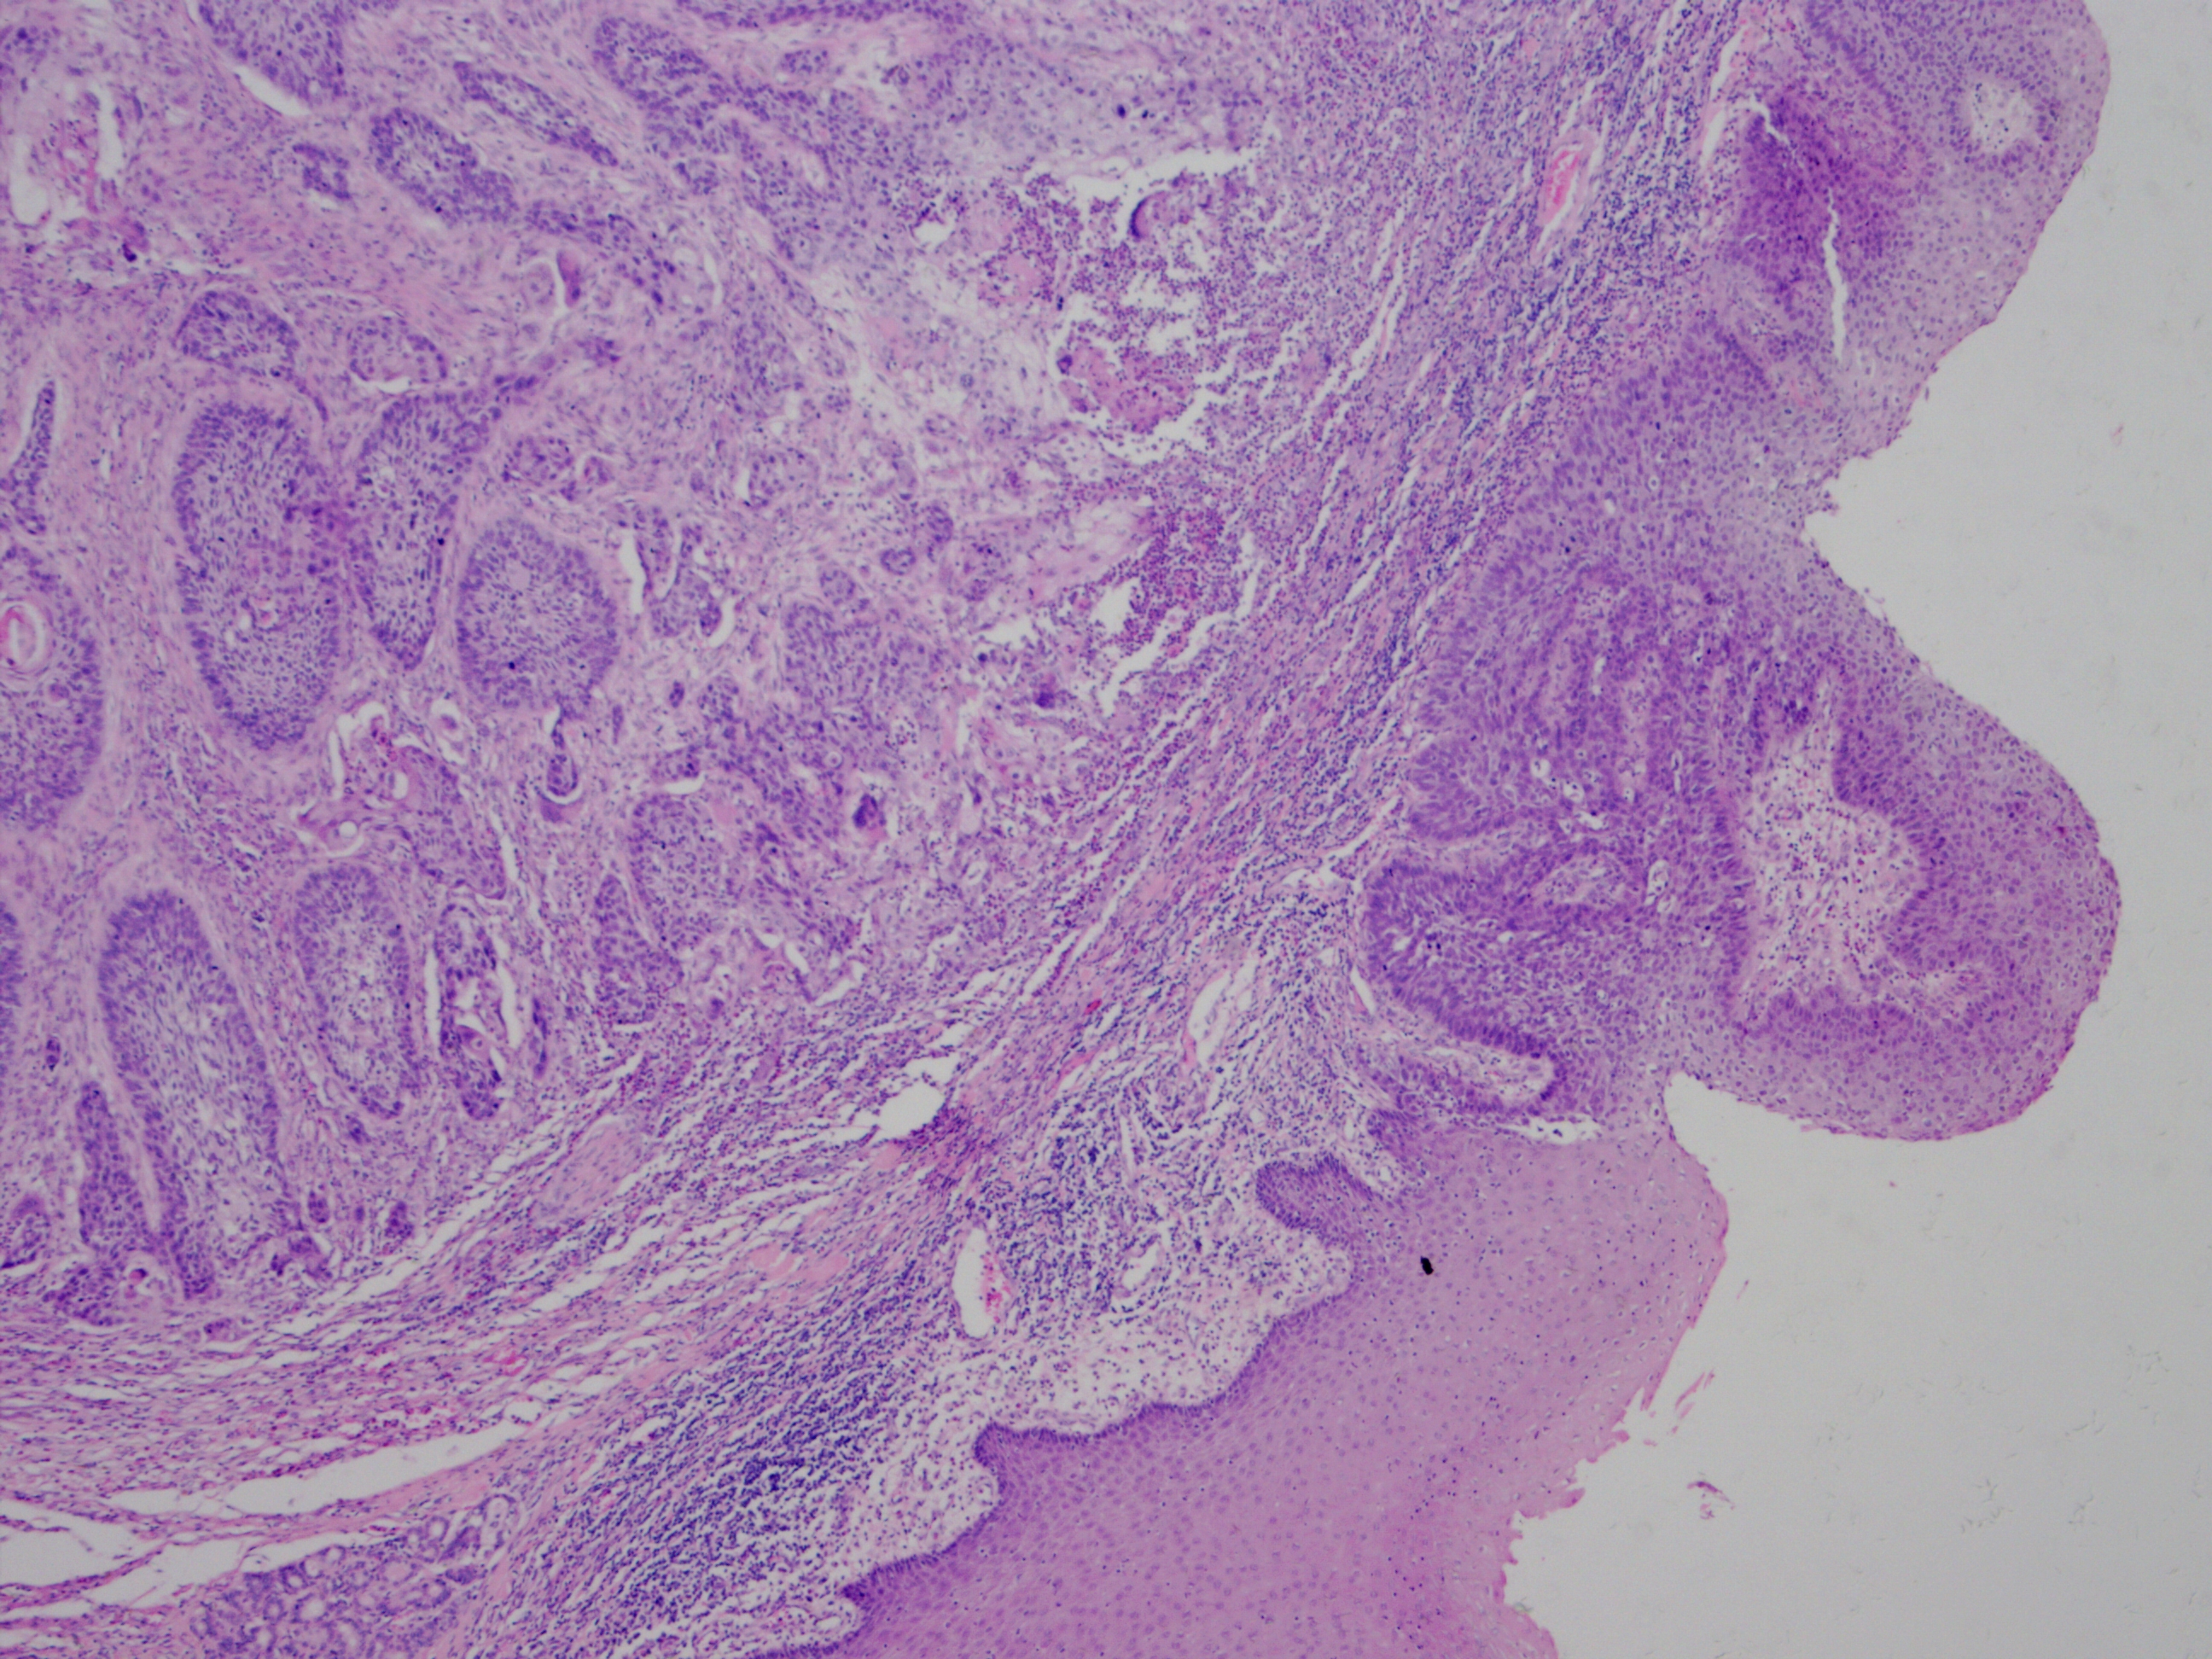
Figure 1. H&E, total magnification 40×.
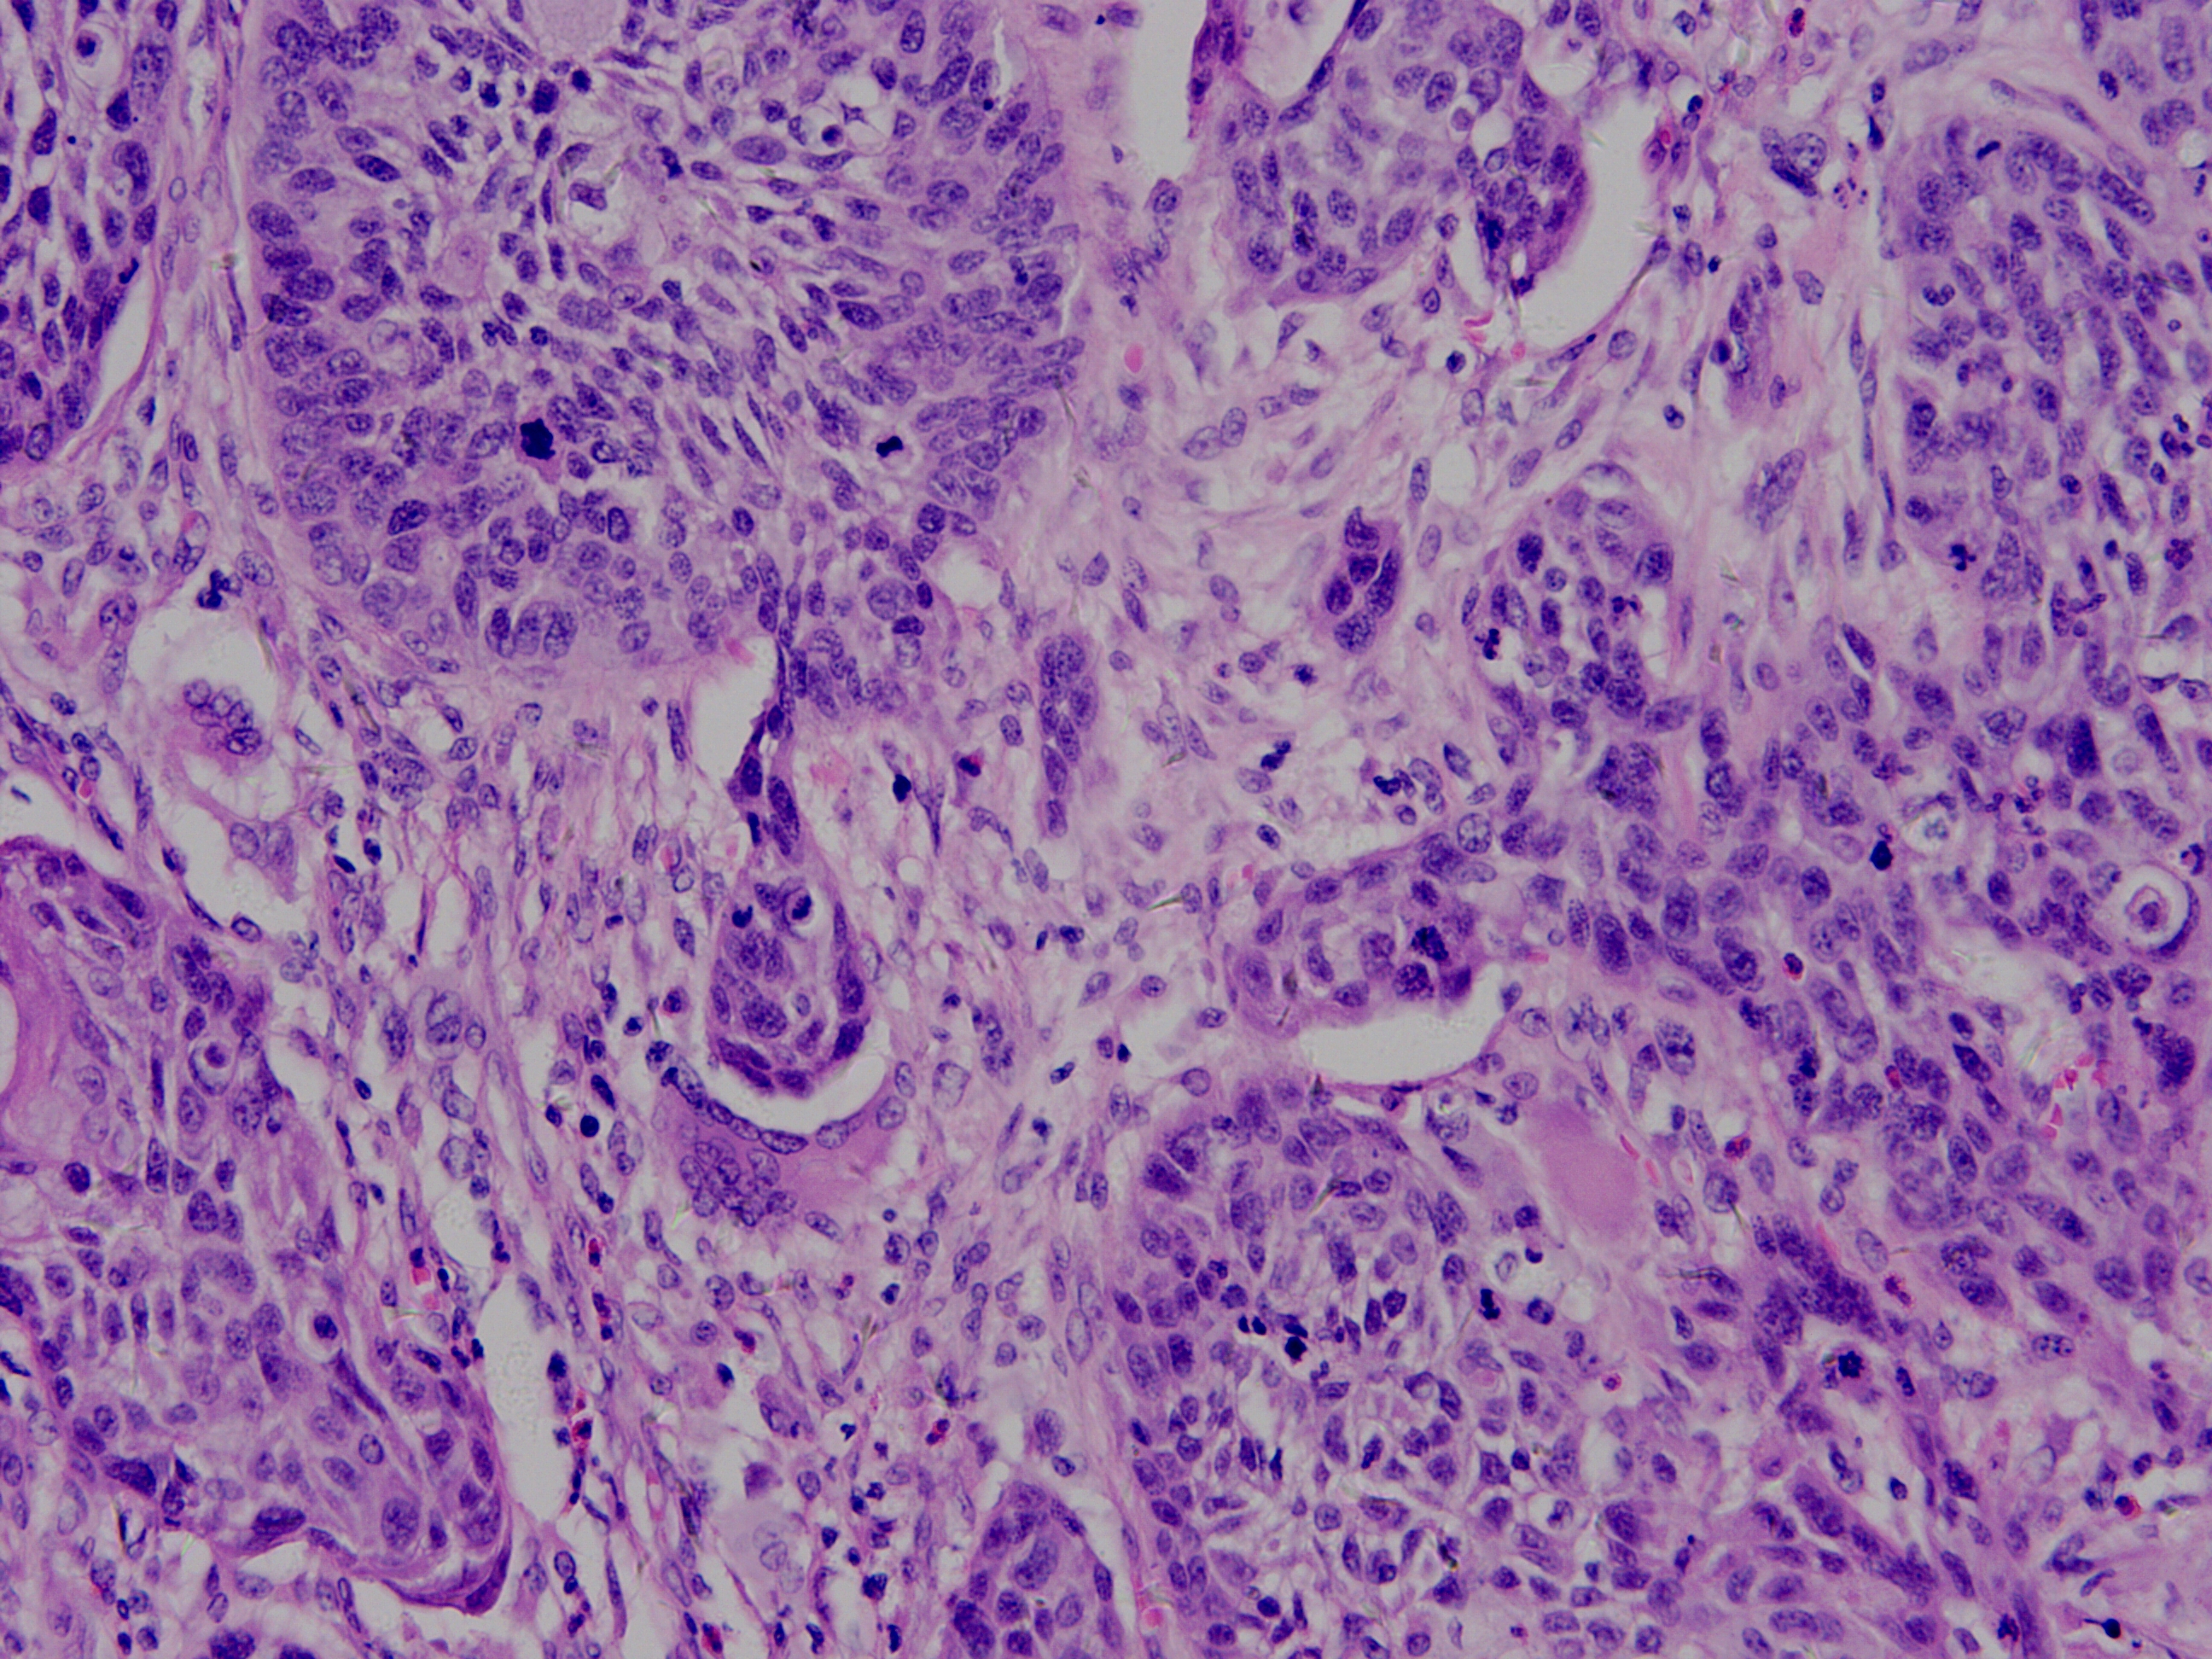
Figure 2. H&E, total magnification 200×.
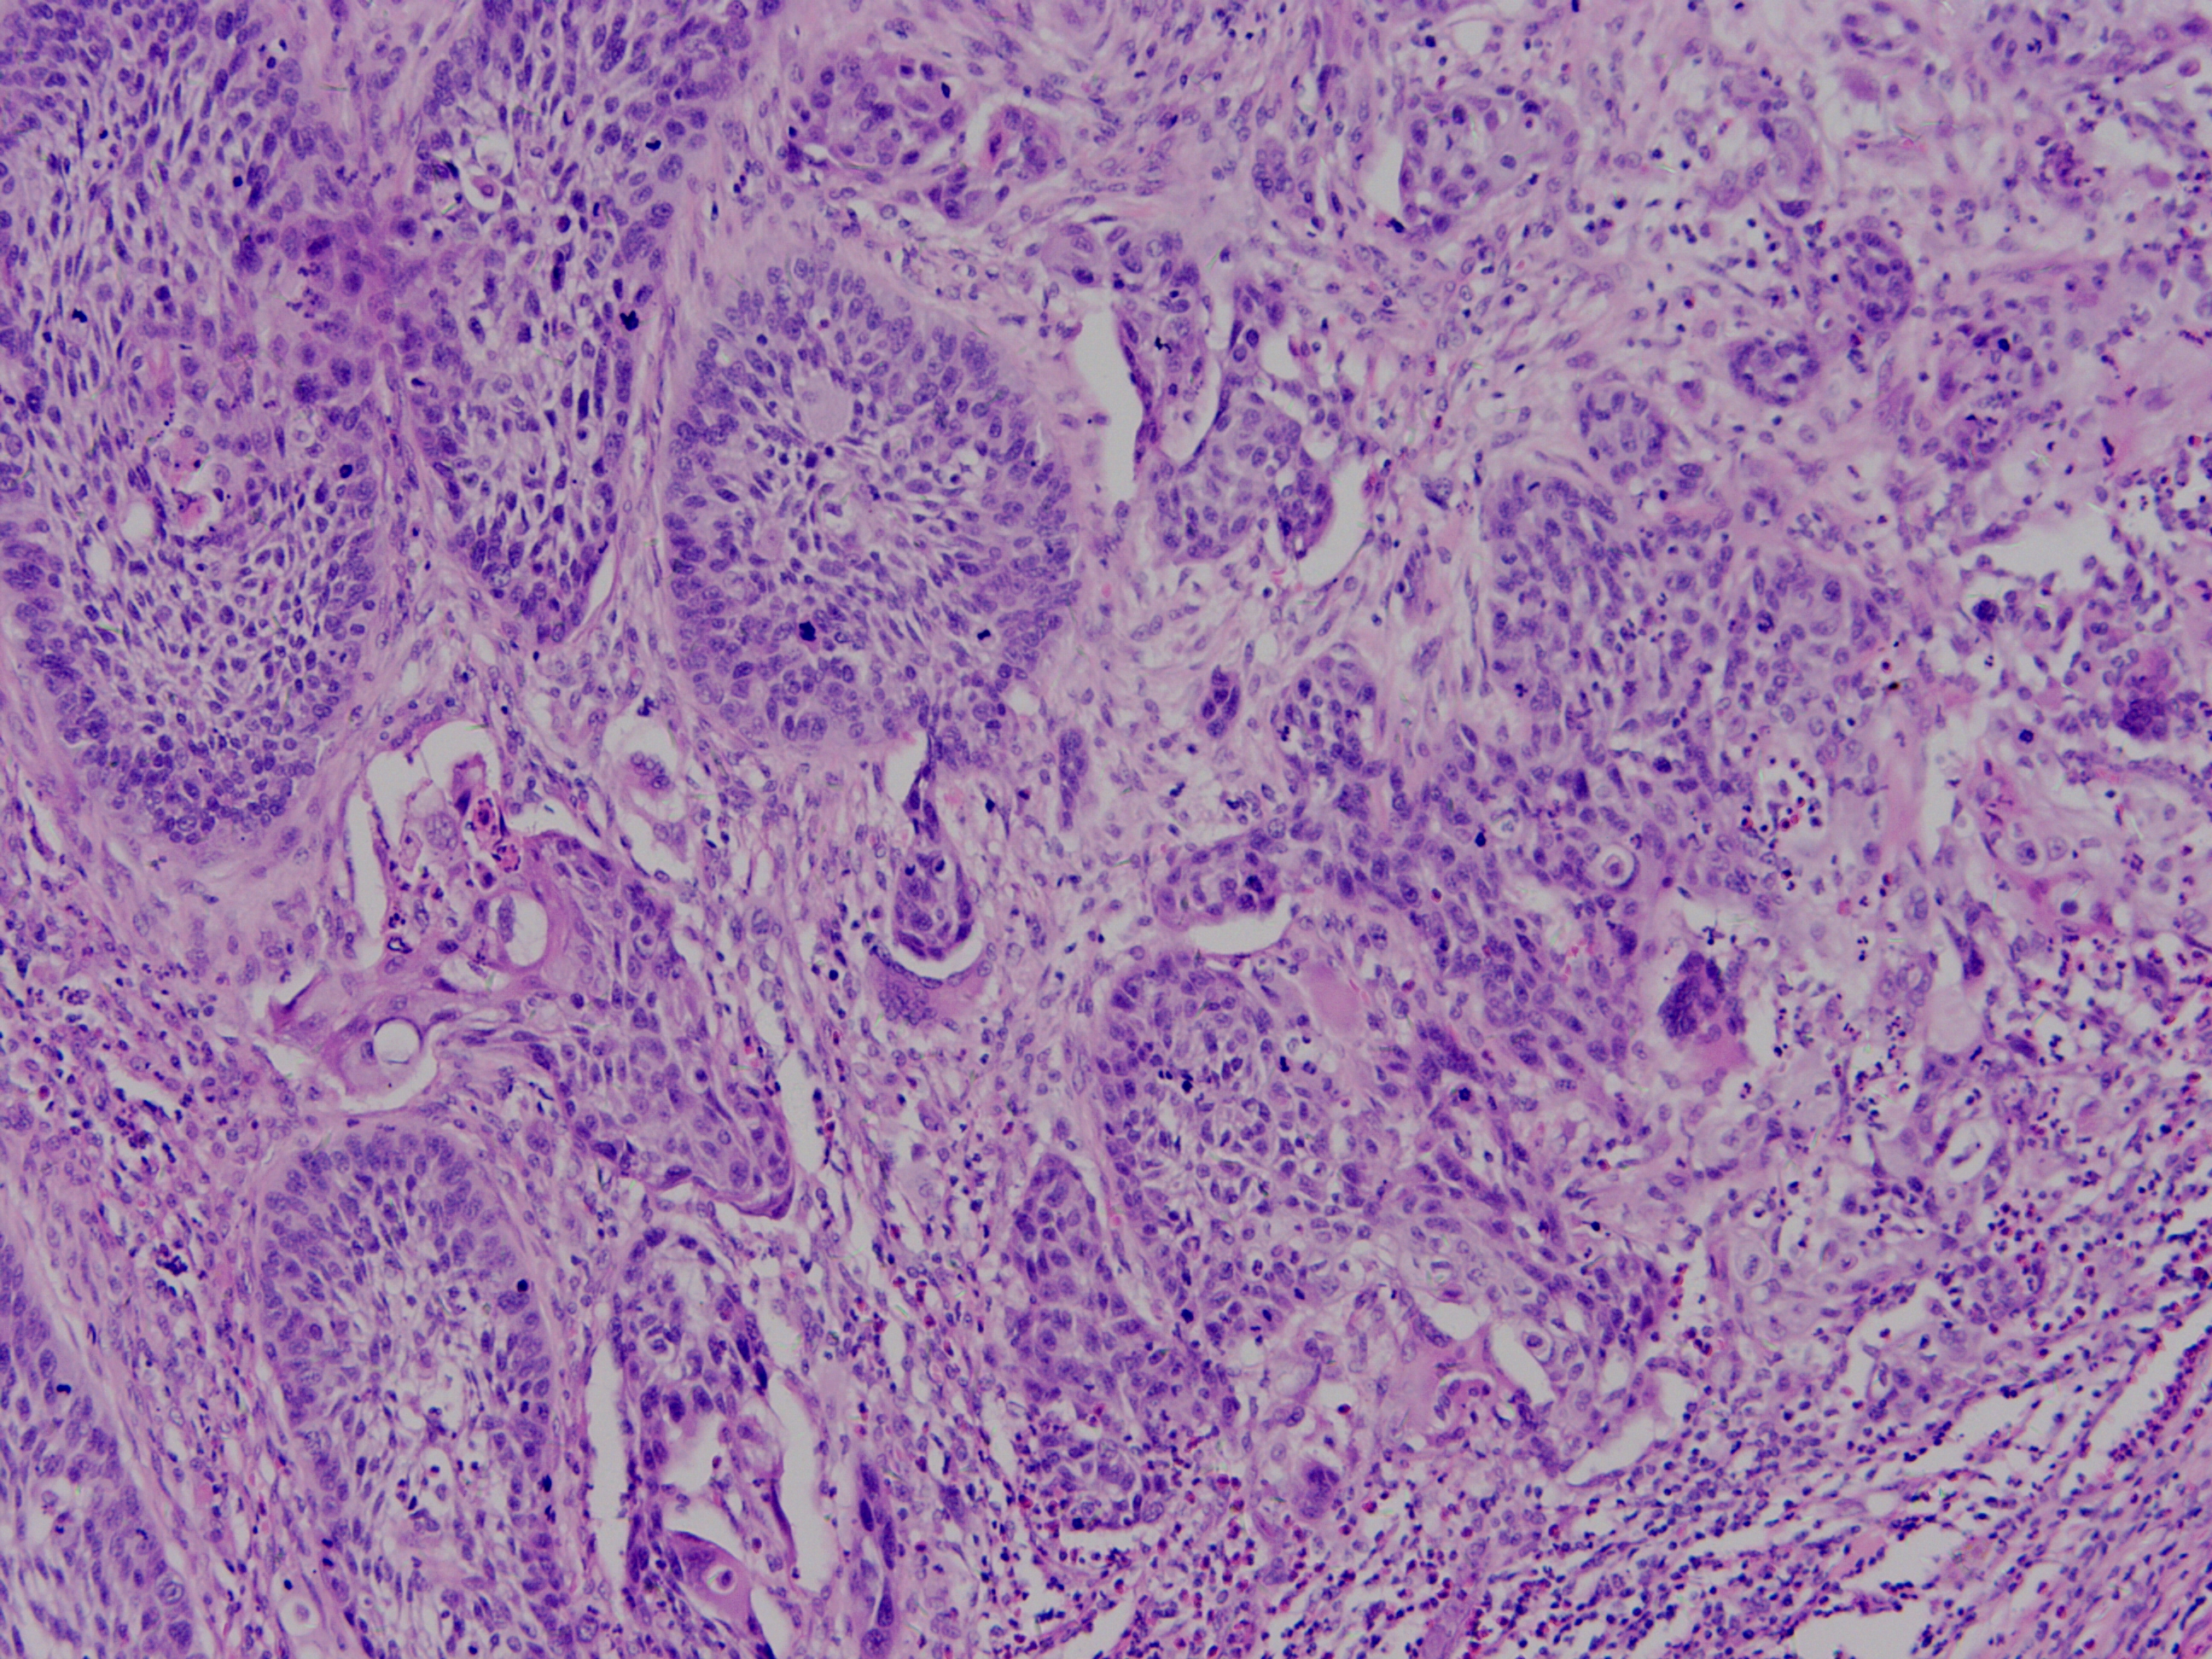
Figure 3. H&E, total magnification 100×.
Formalin-fixed, paraffin-embedded tissue from the tongue, stained with H&E; three microscope photos from the tumor.
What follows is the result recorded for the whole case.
The recorded diagnosis is moderately differentiated squamous cell carcinoma of the tongue.